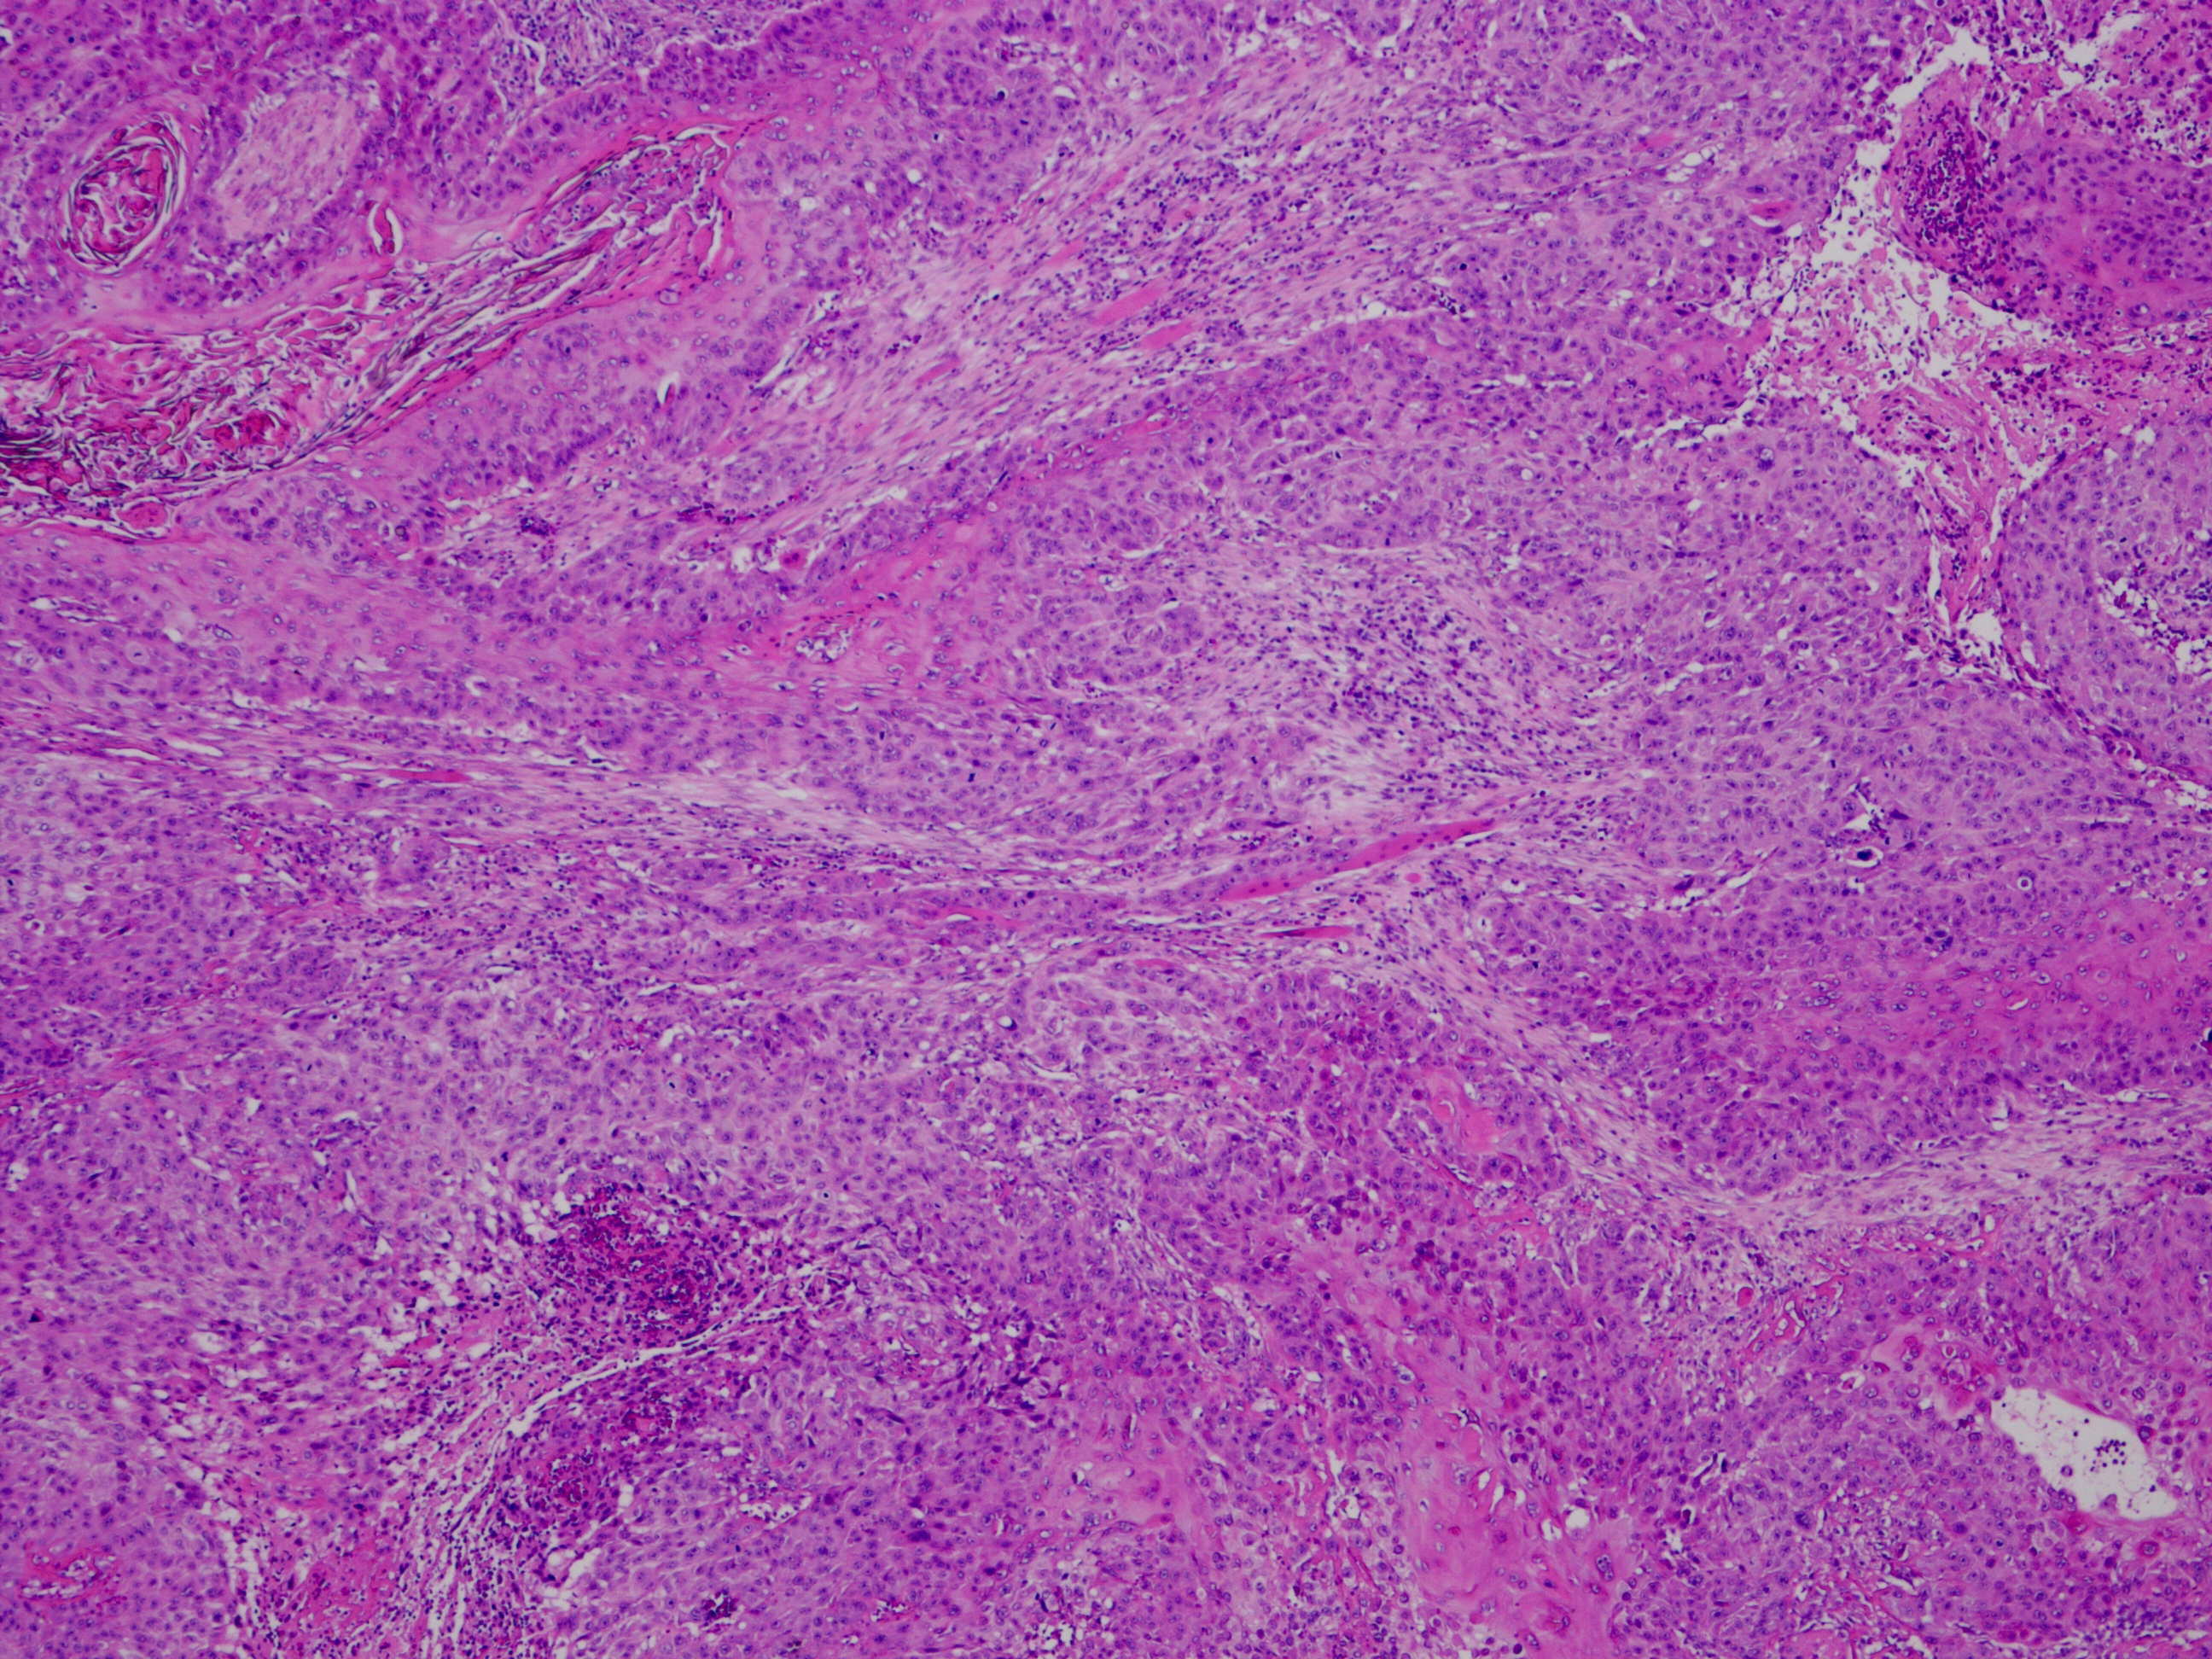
Above: original magnification ×40.
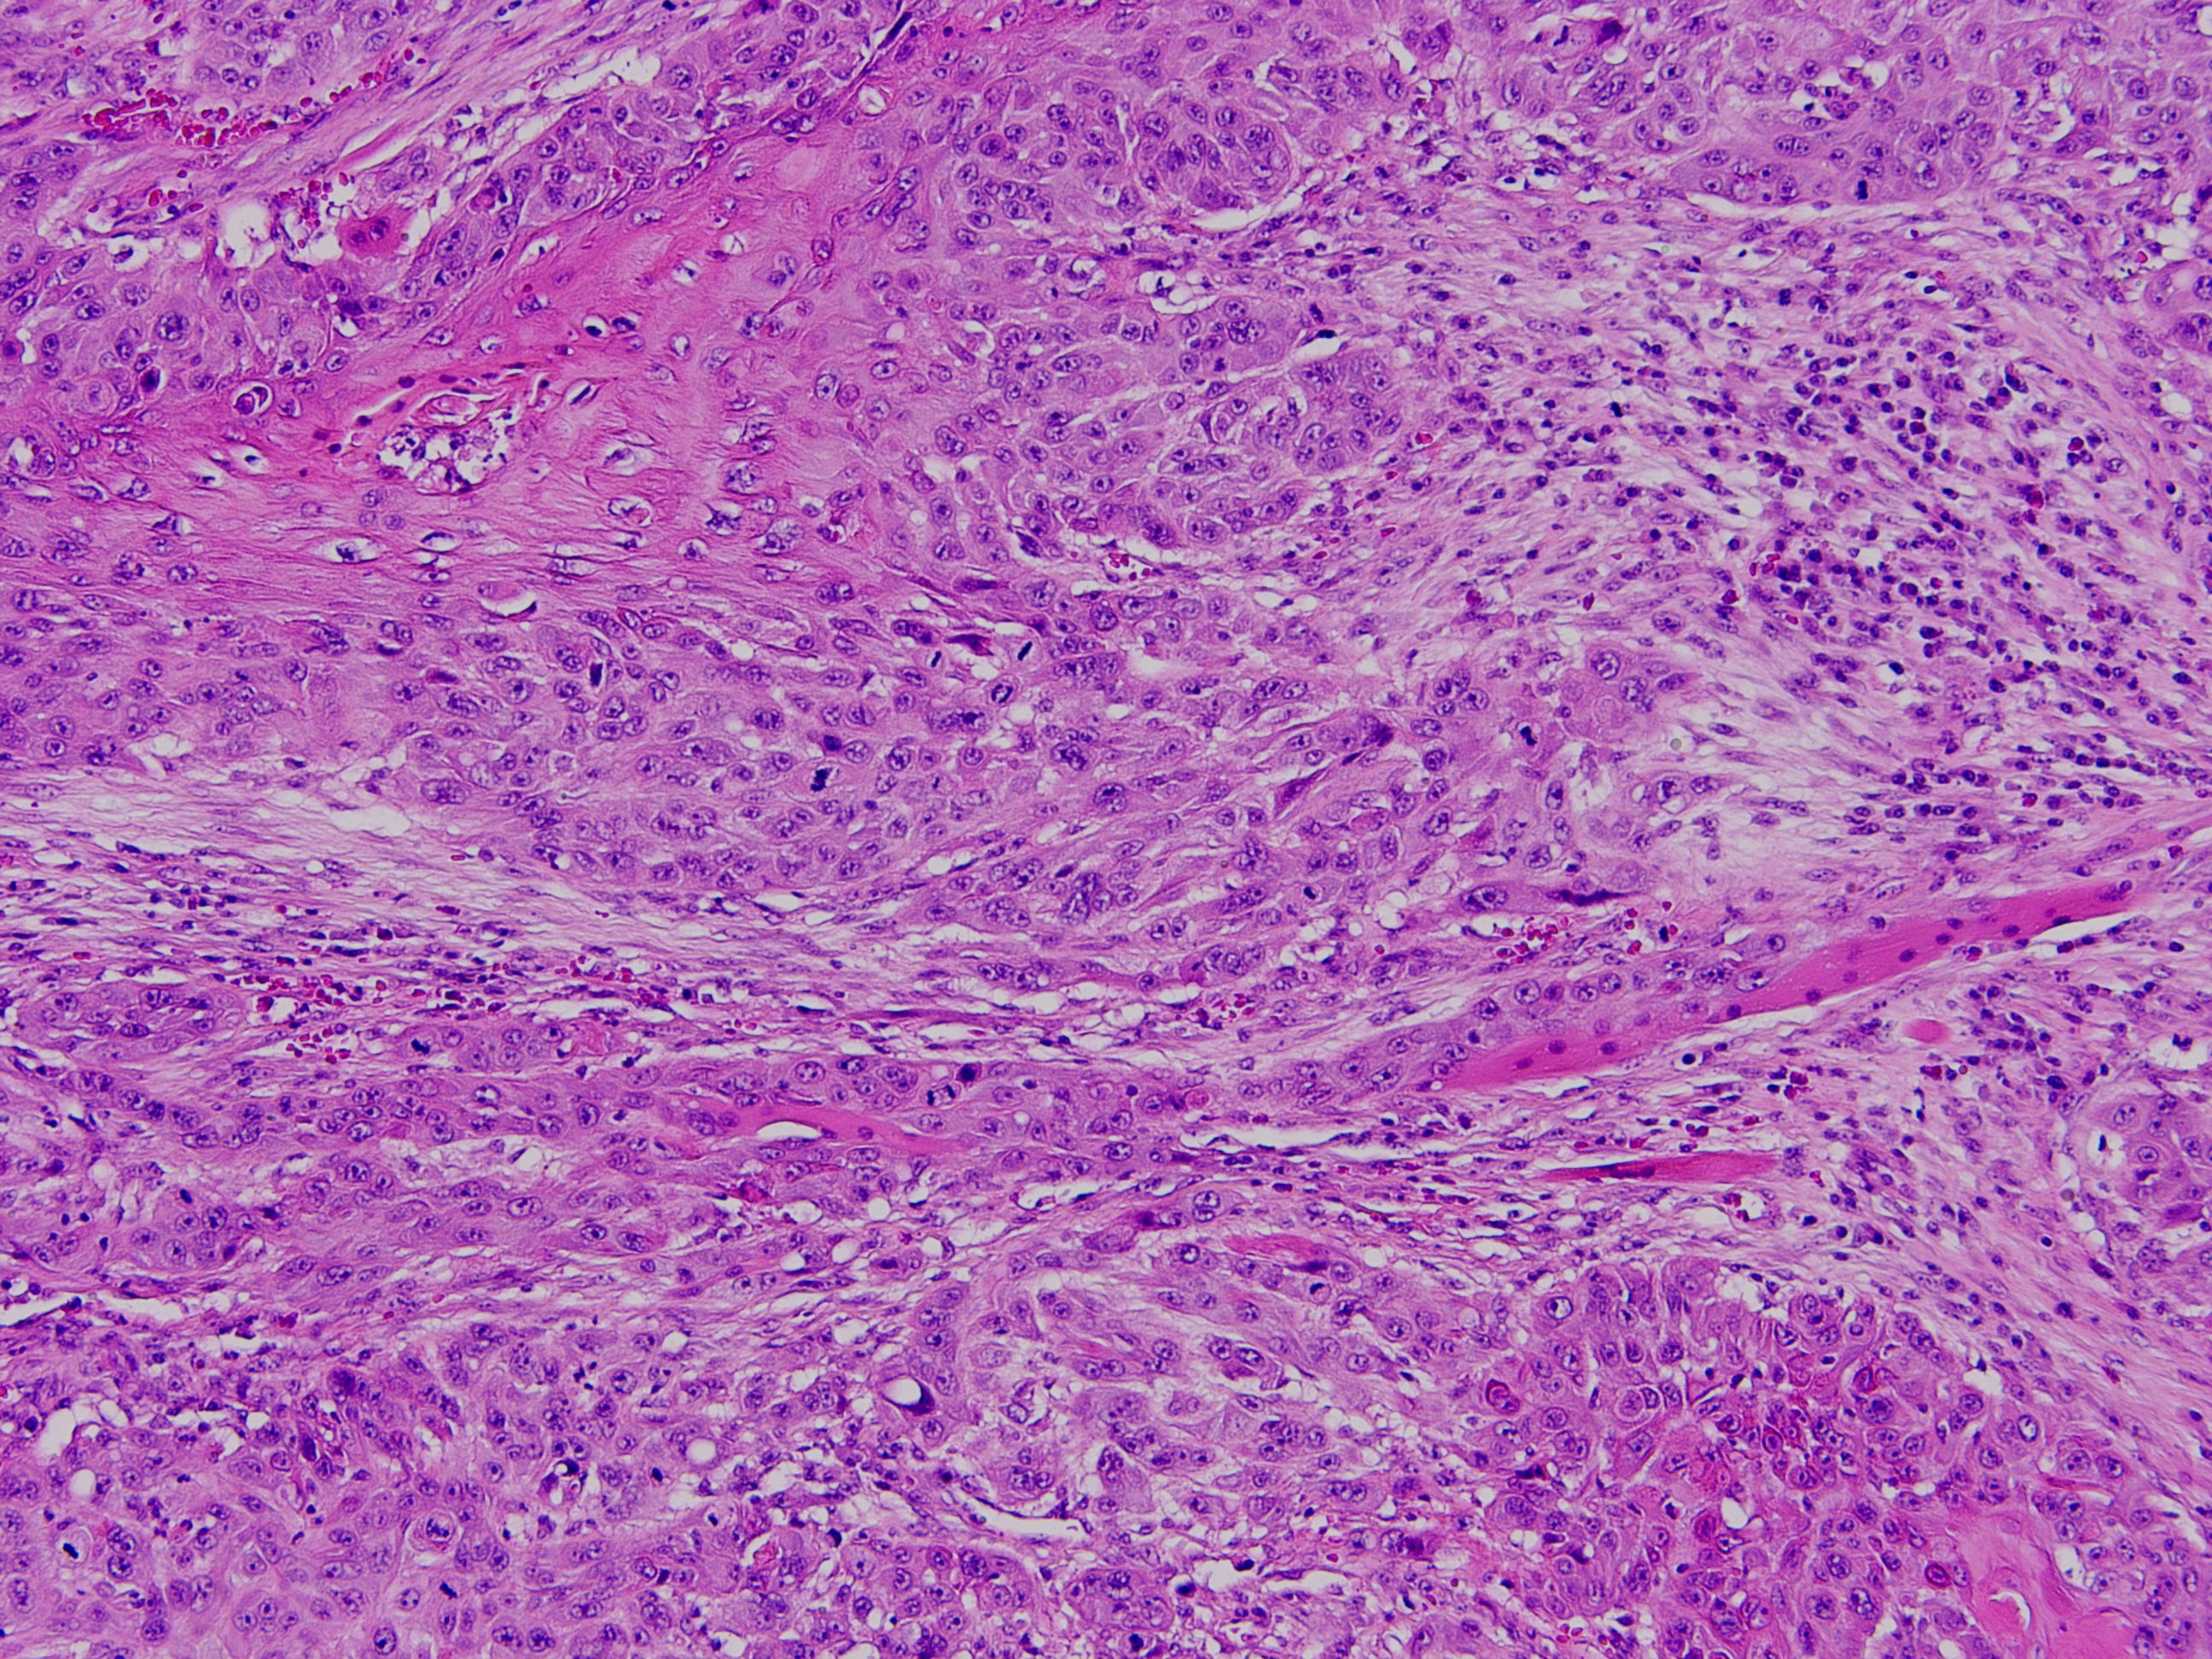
Above: original magnification ×100.
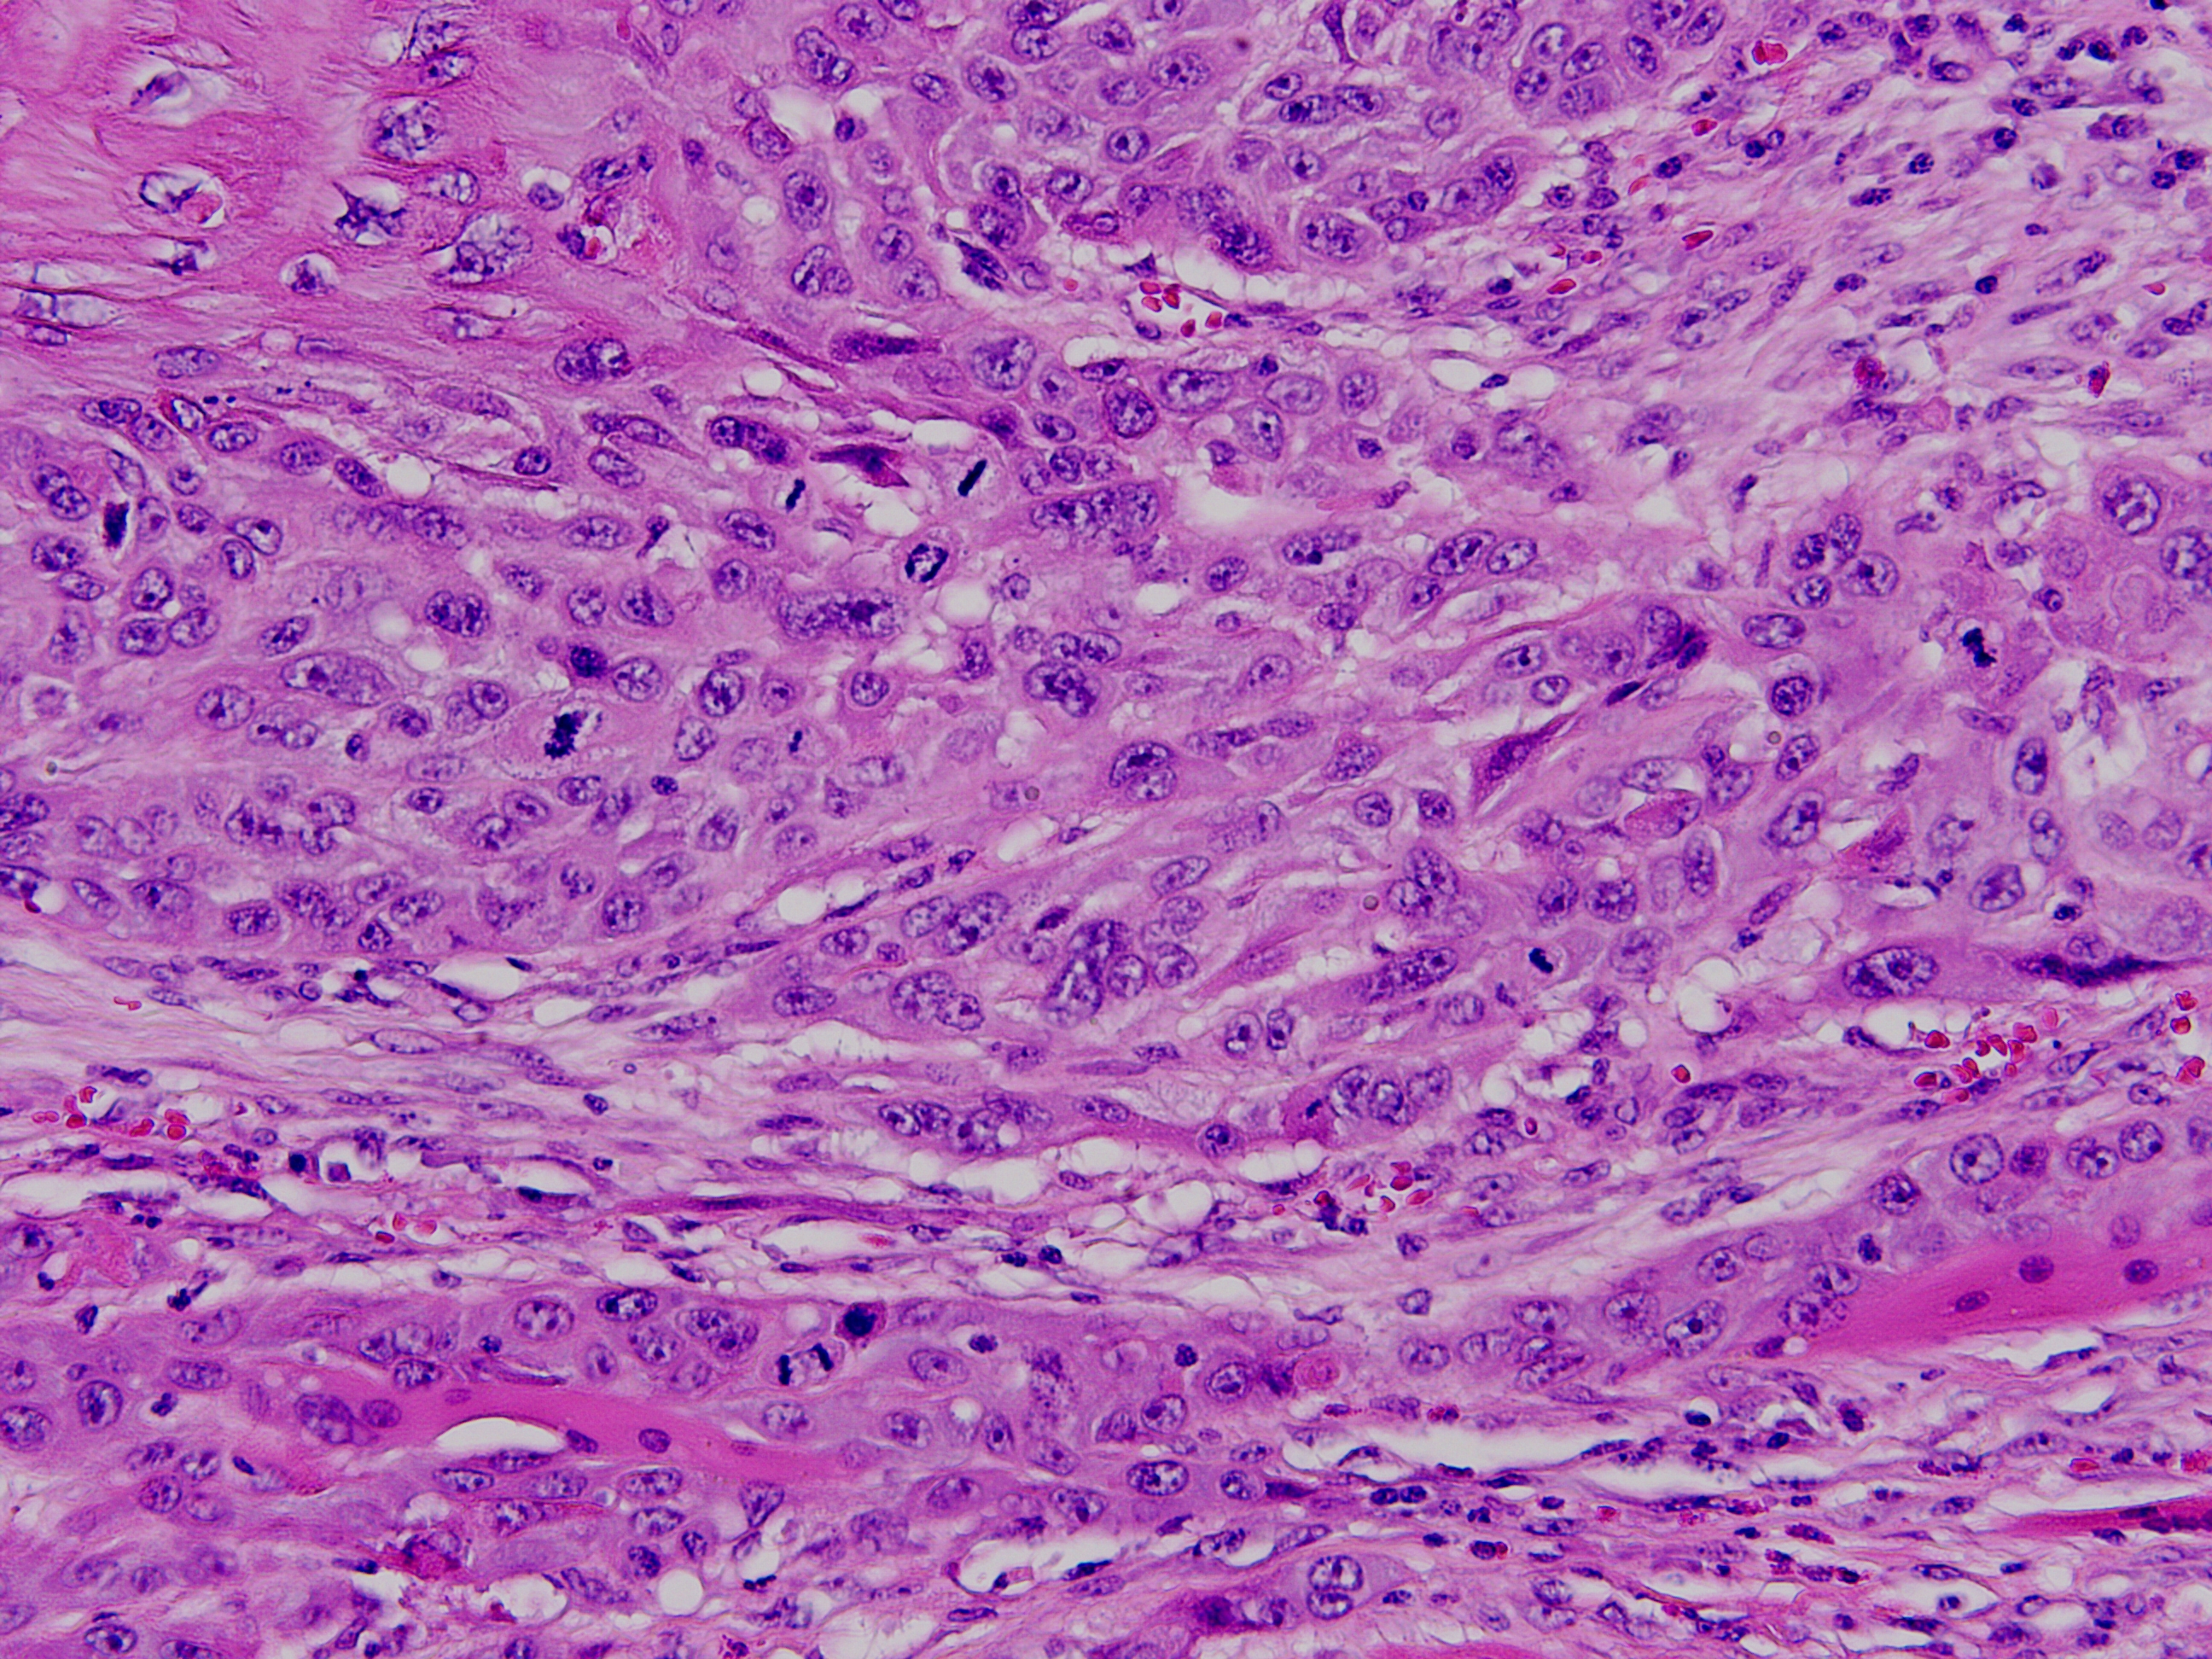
Above: original magnification ×200.
Three microscope photos: a lesion removed from the tongue, stained with H&E, showing the center of the lesion.
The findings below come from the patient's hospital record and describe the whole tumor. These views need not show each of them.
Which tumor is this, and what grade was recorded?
Moderately differentiated squamous cell carcinoma of the tongue.
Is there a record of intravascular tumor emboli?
No, none was recorded.
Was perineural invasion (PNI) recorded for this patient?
No.
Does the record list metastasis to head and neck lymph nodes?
No.
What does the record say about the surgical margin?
Negative.